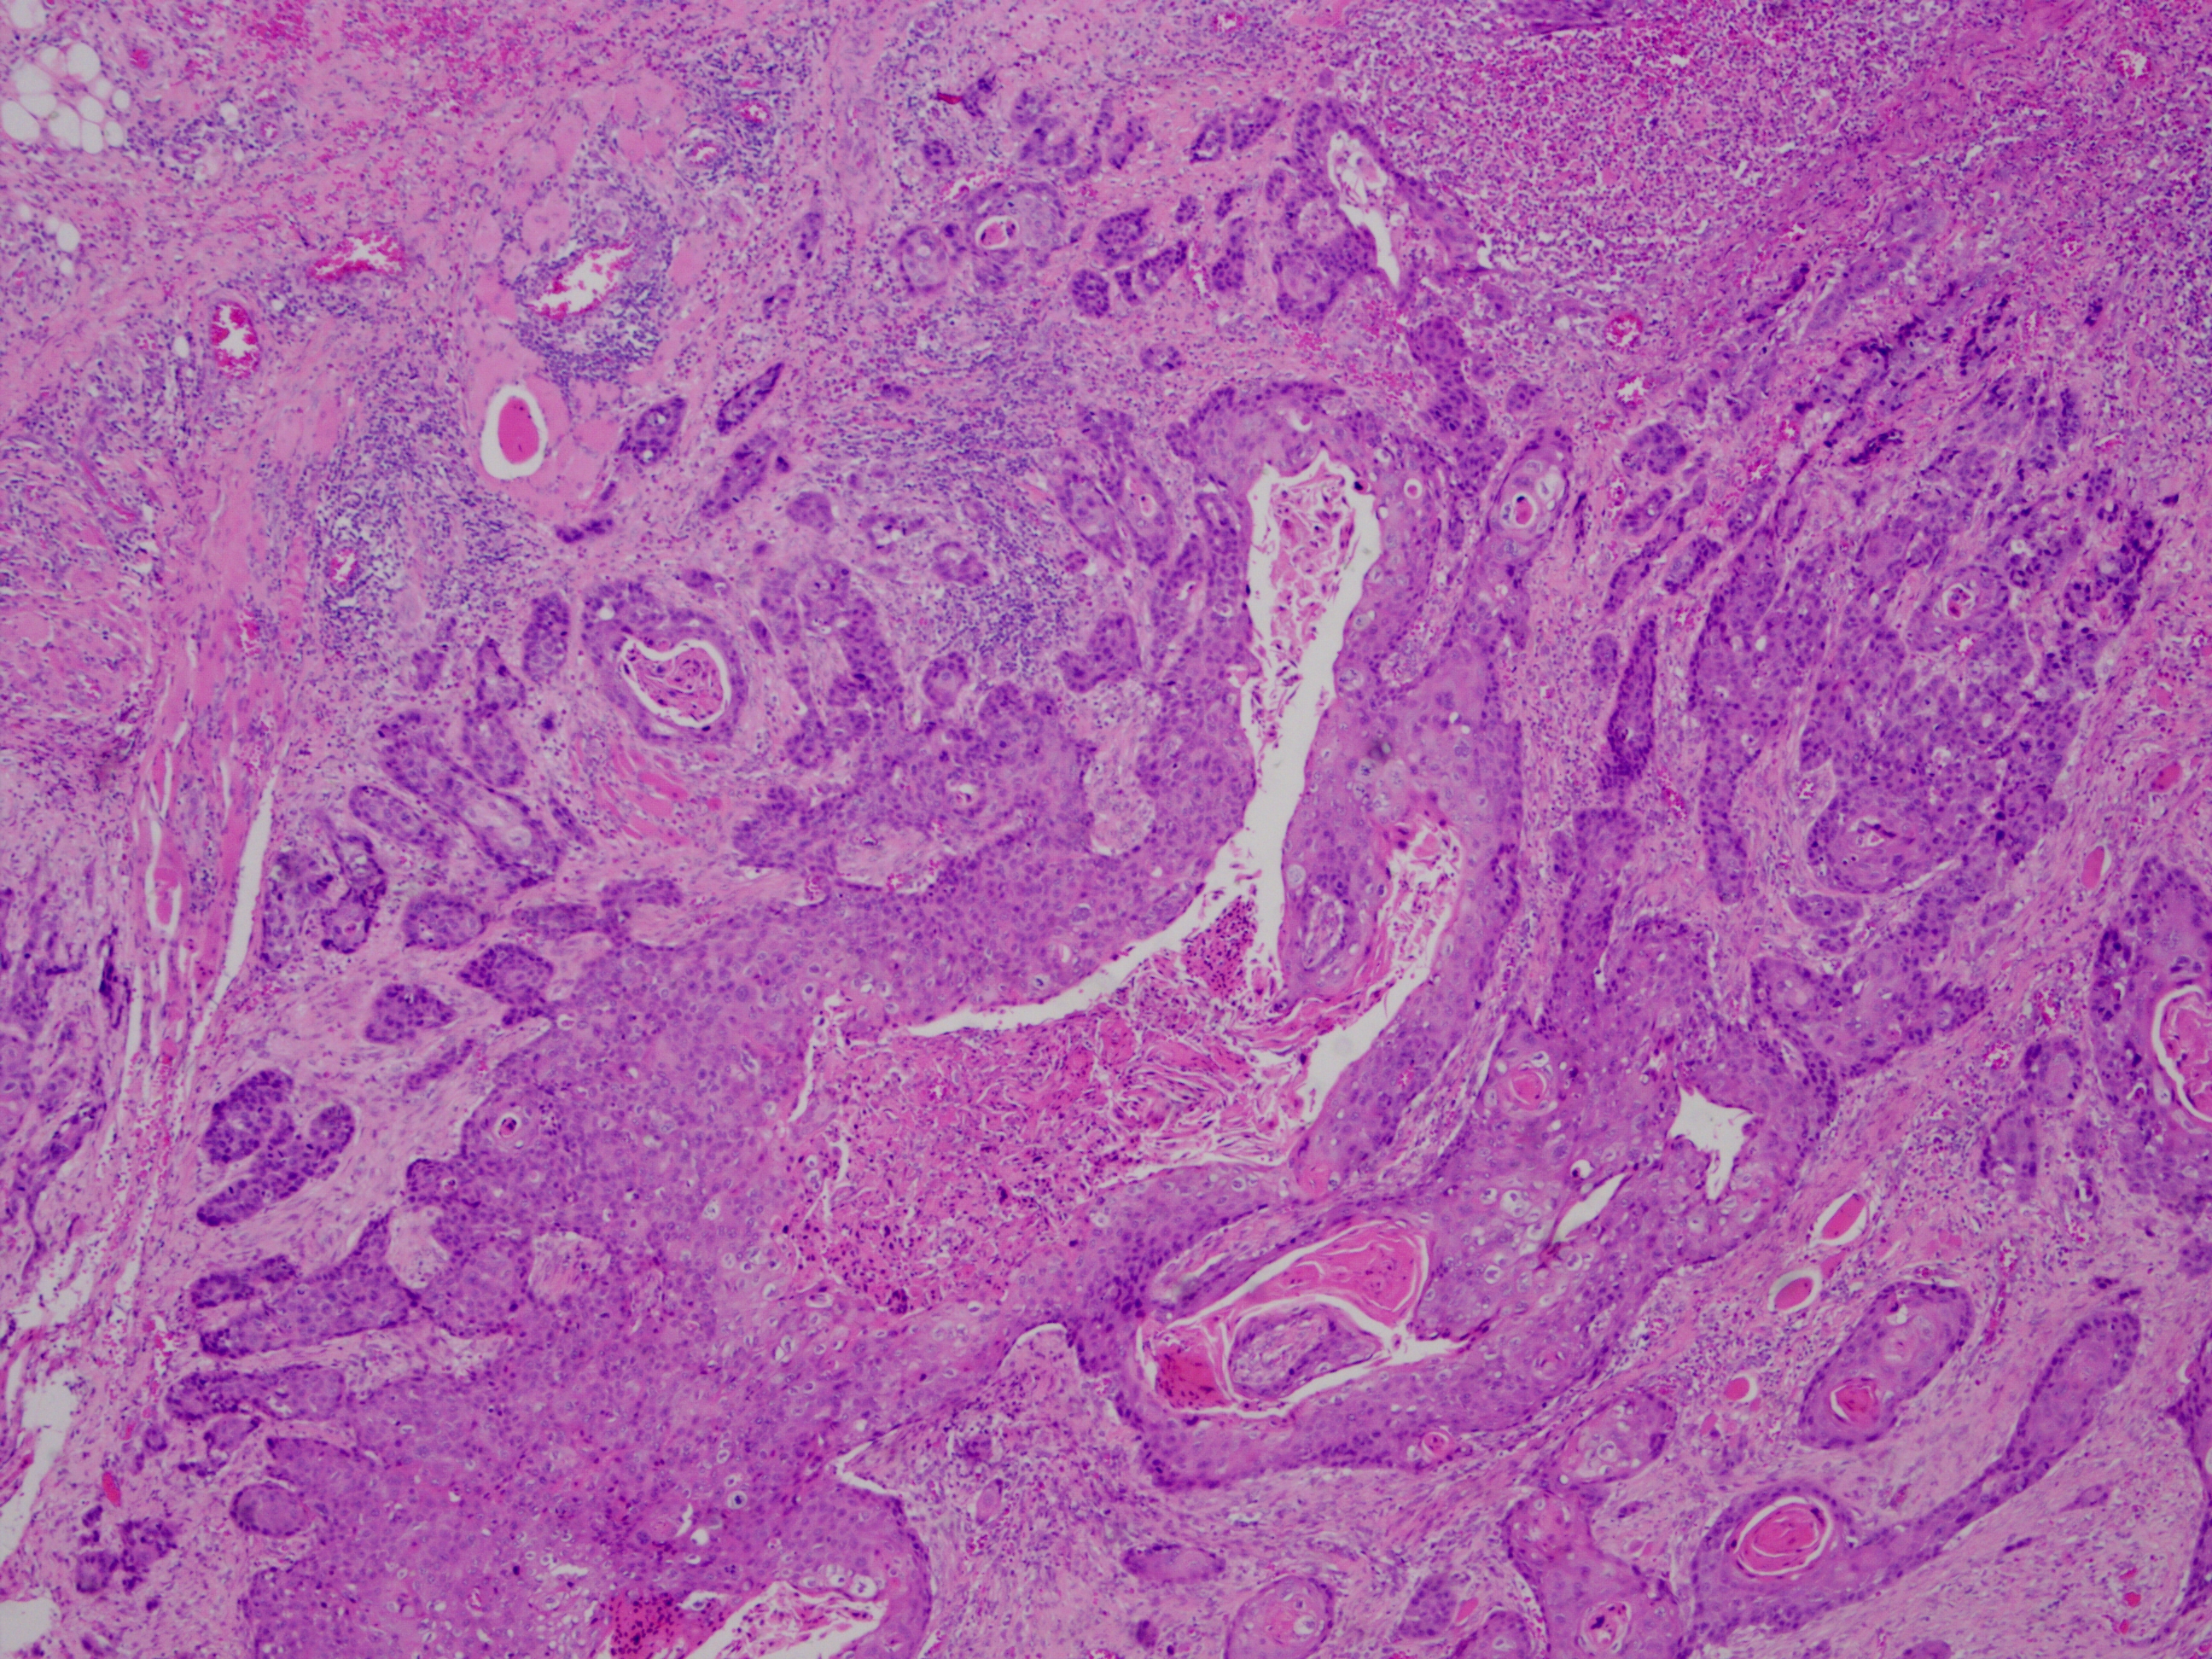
Figure 1. H&E, original magnification x40.
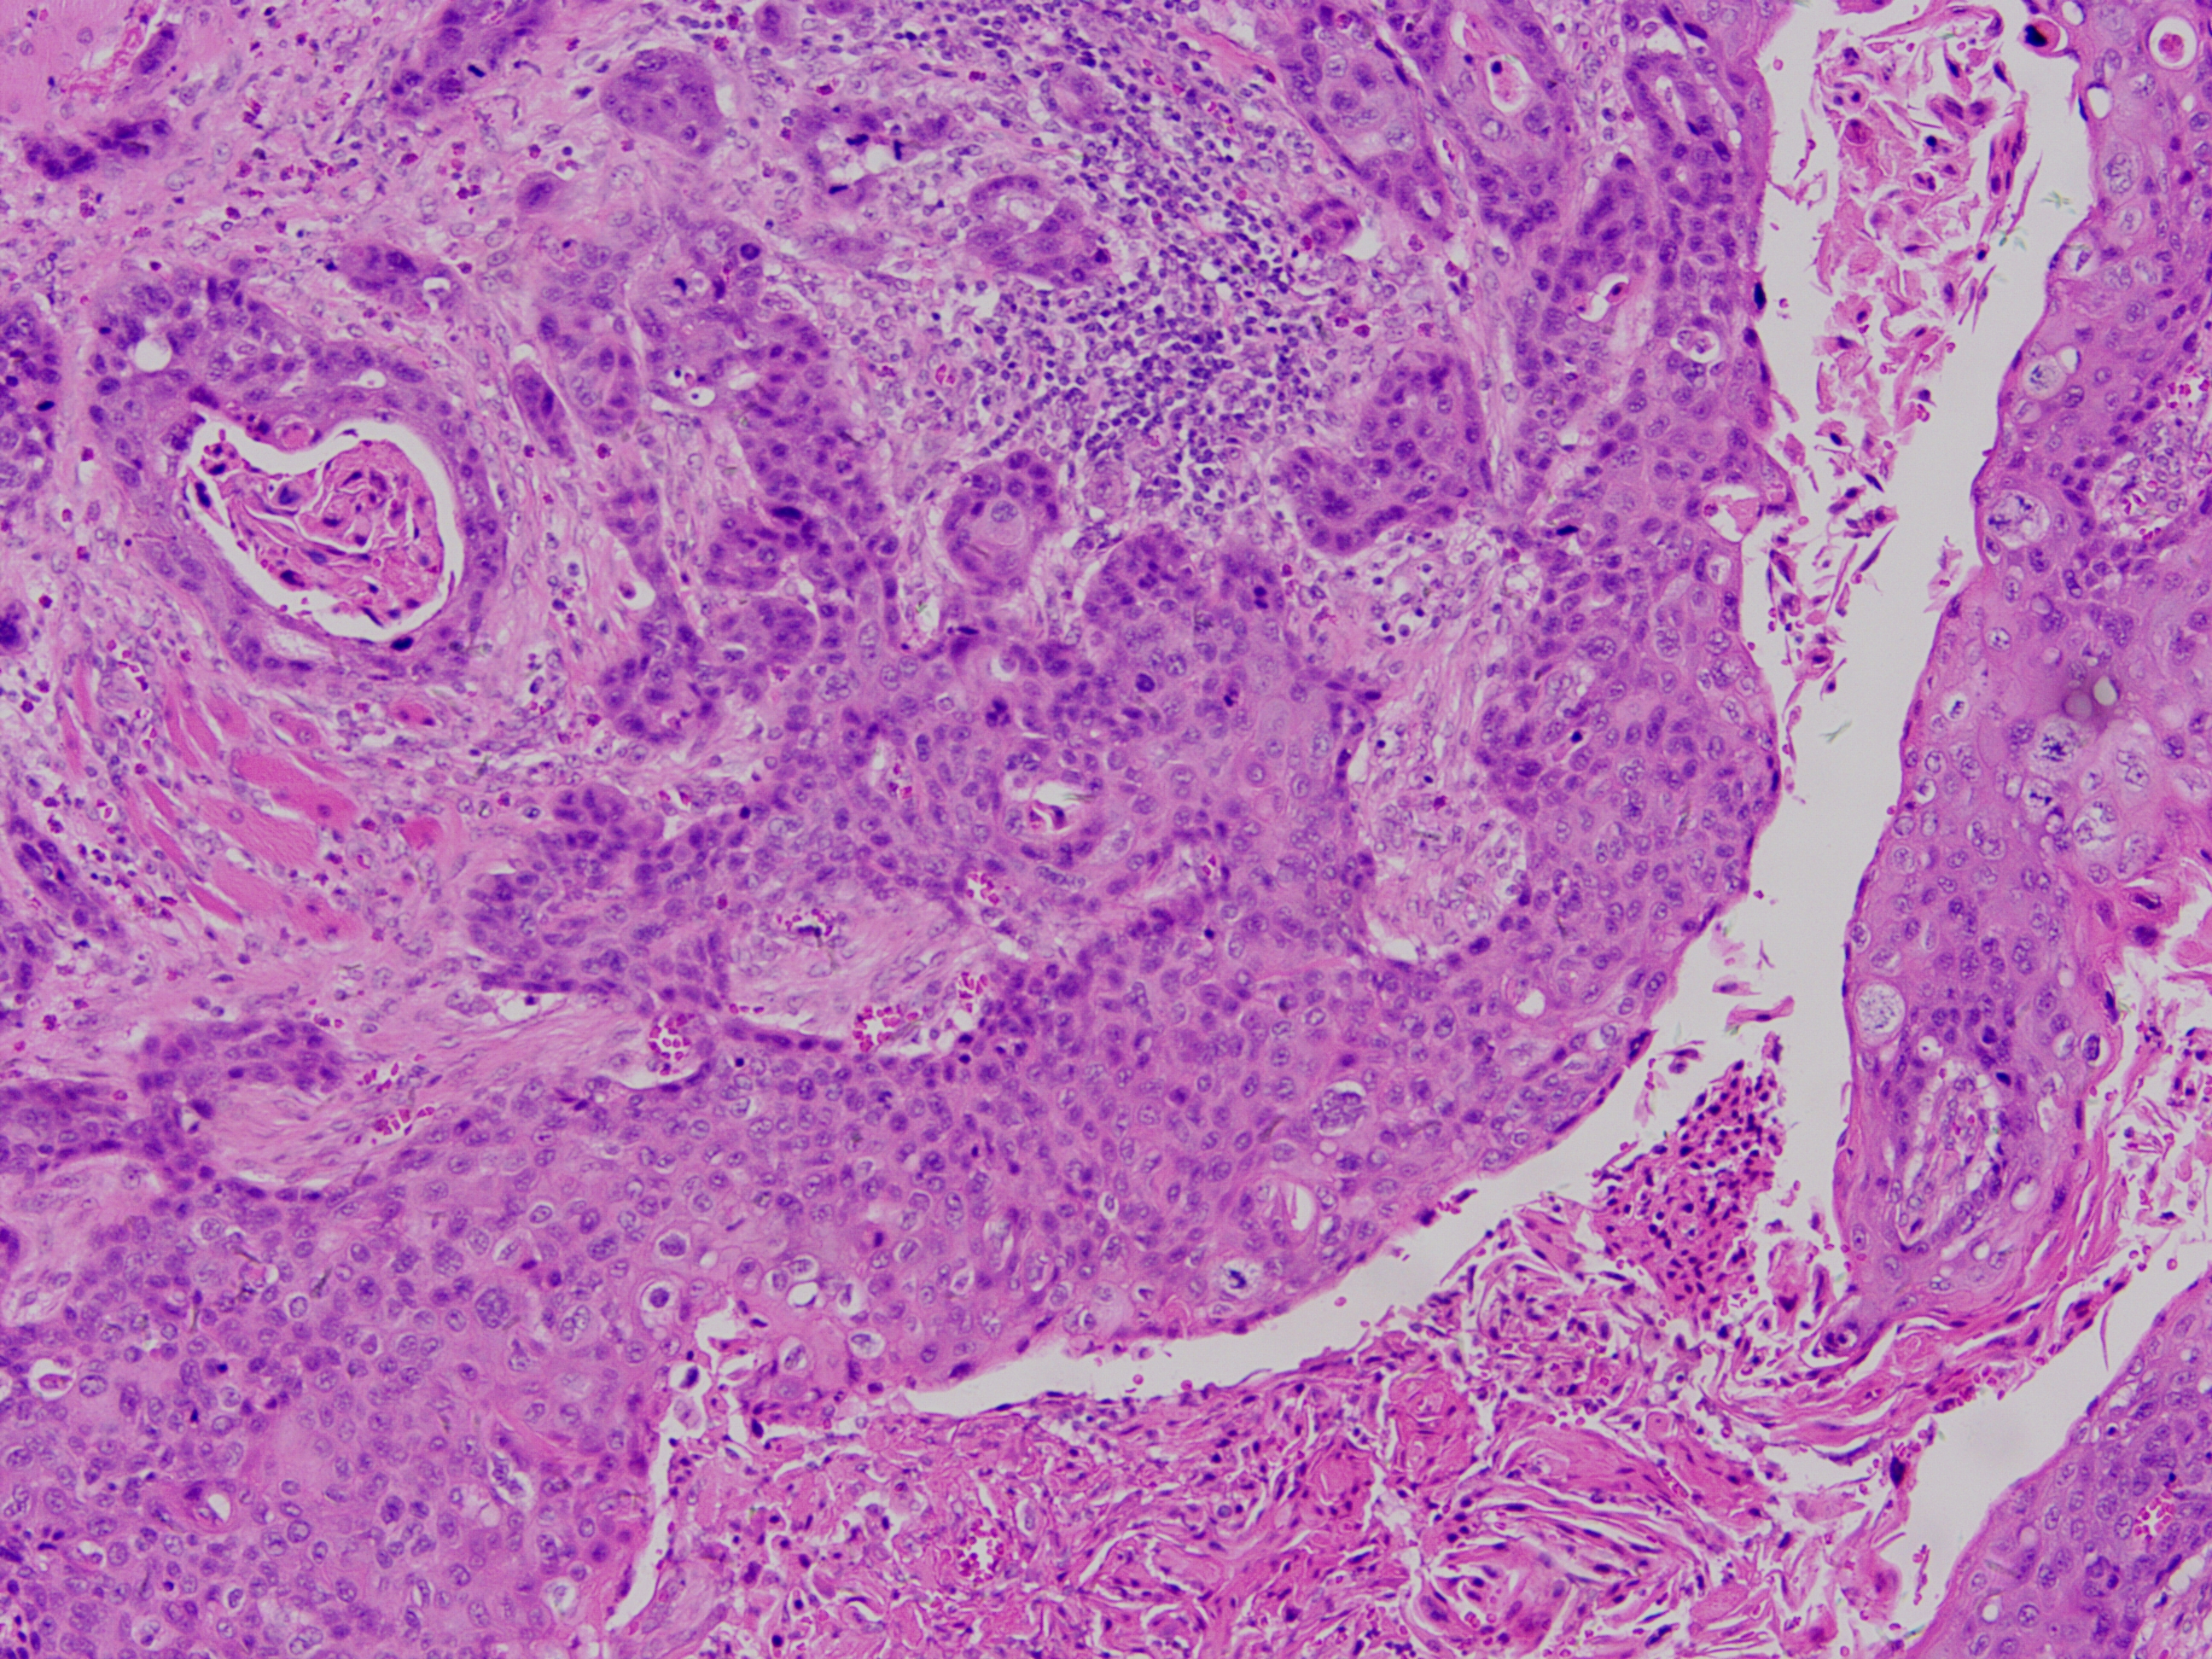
Figure 2. H&E, original magnification x100.
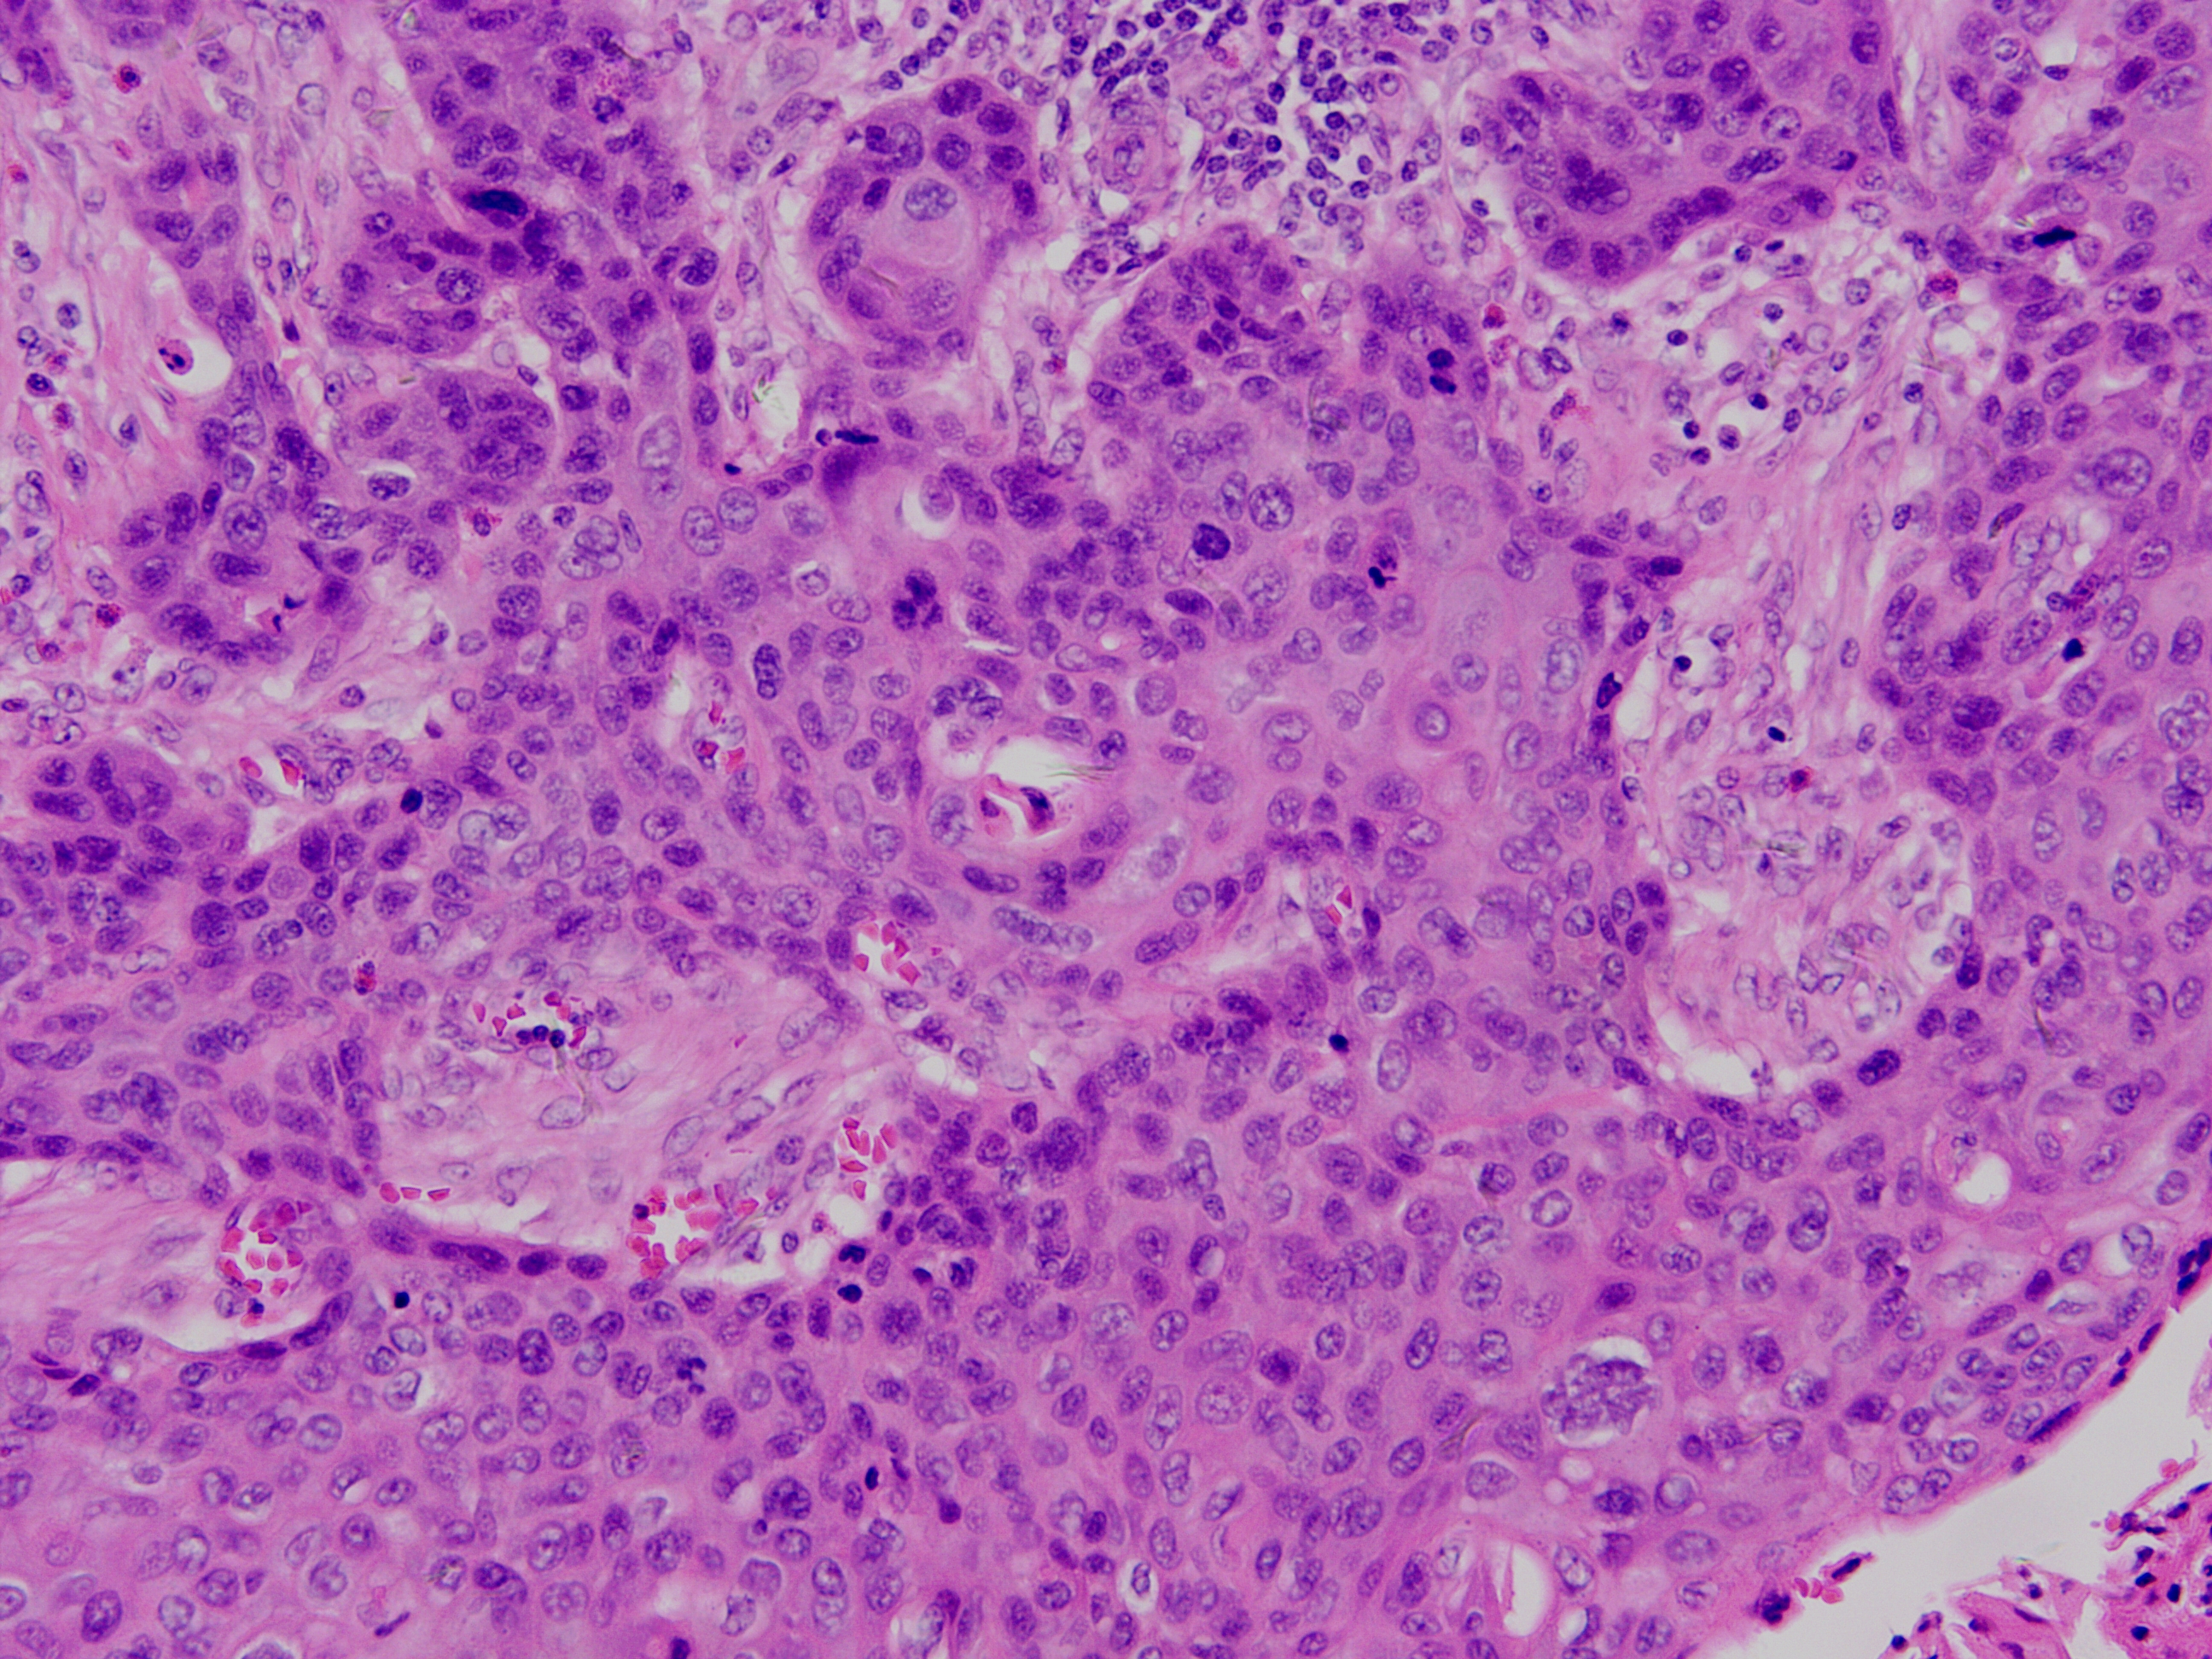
Figure 3. H&E, original magnification x200.
H&E section from the oropharynx or palate showing the tumor.
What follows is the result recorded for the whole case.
The tumor was diagnosed as moderately differentiated squamous cell carcinoma (G2).